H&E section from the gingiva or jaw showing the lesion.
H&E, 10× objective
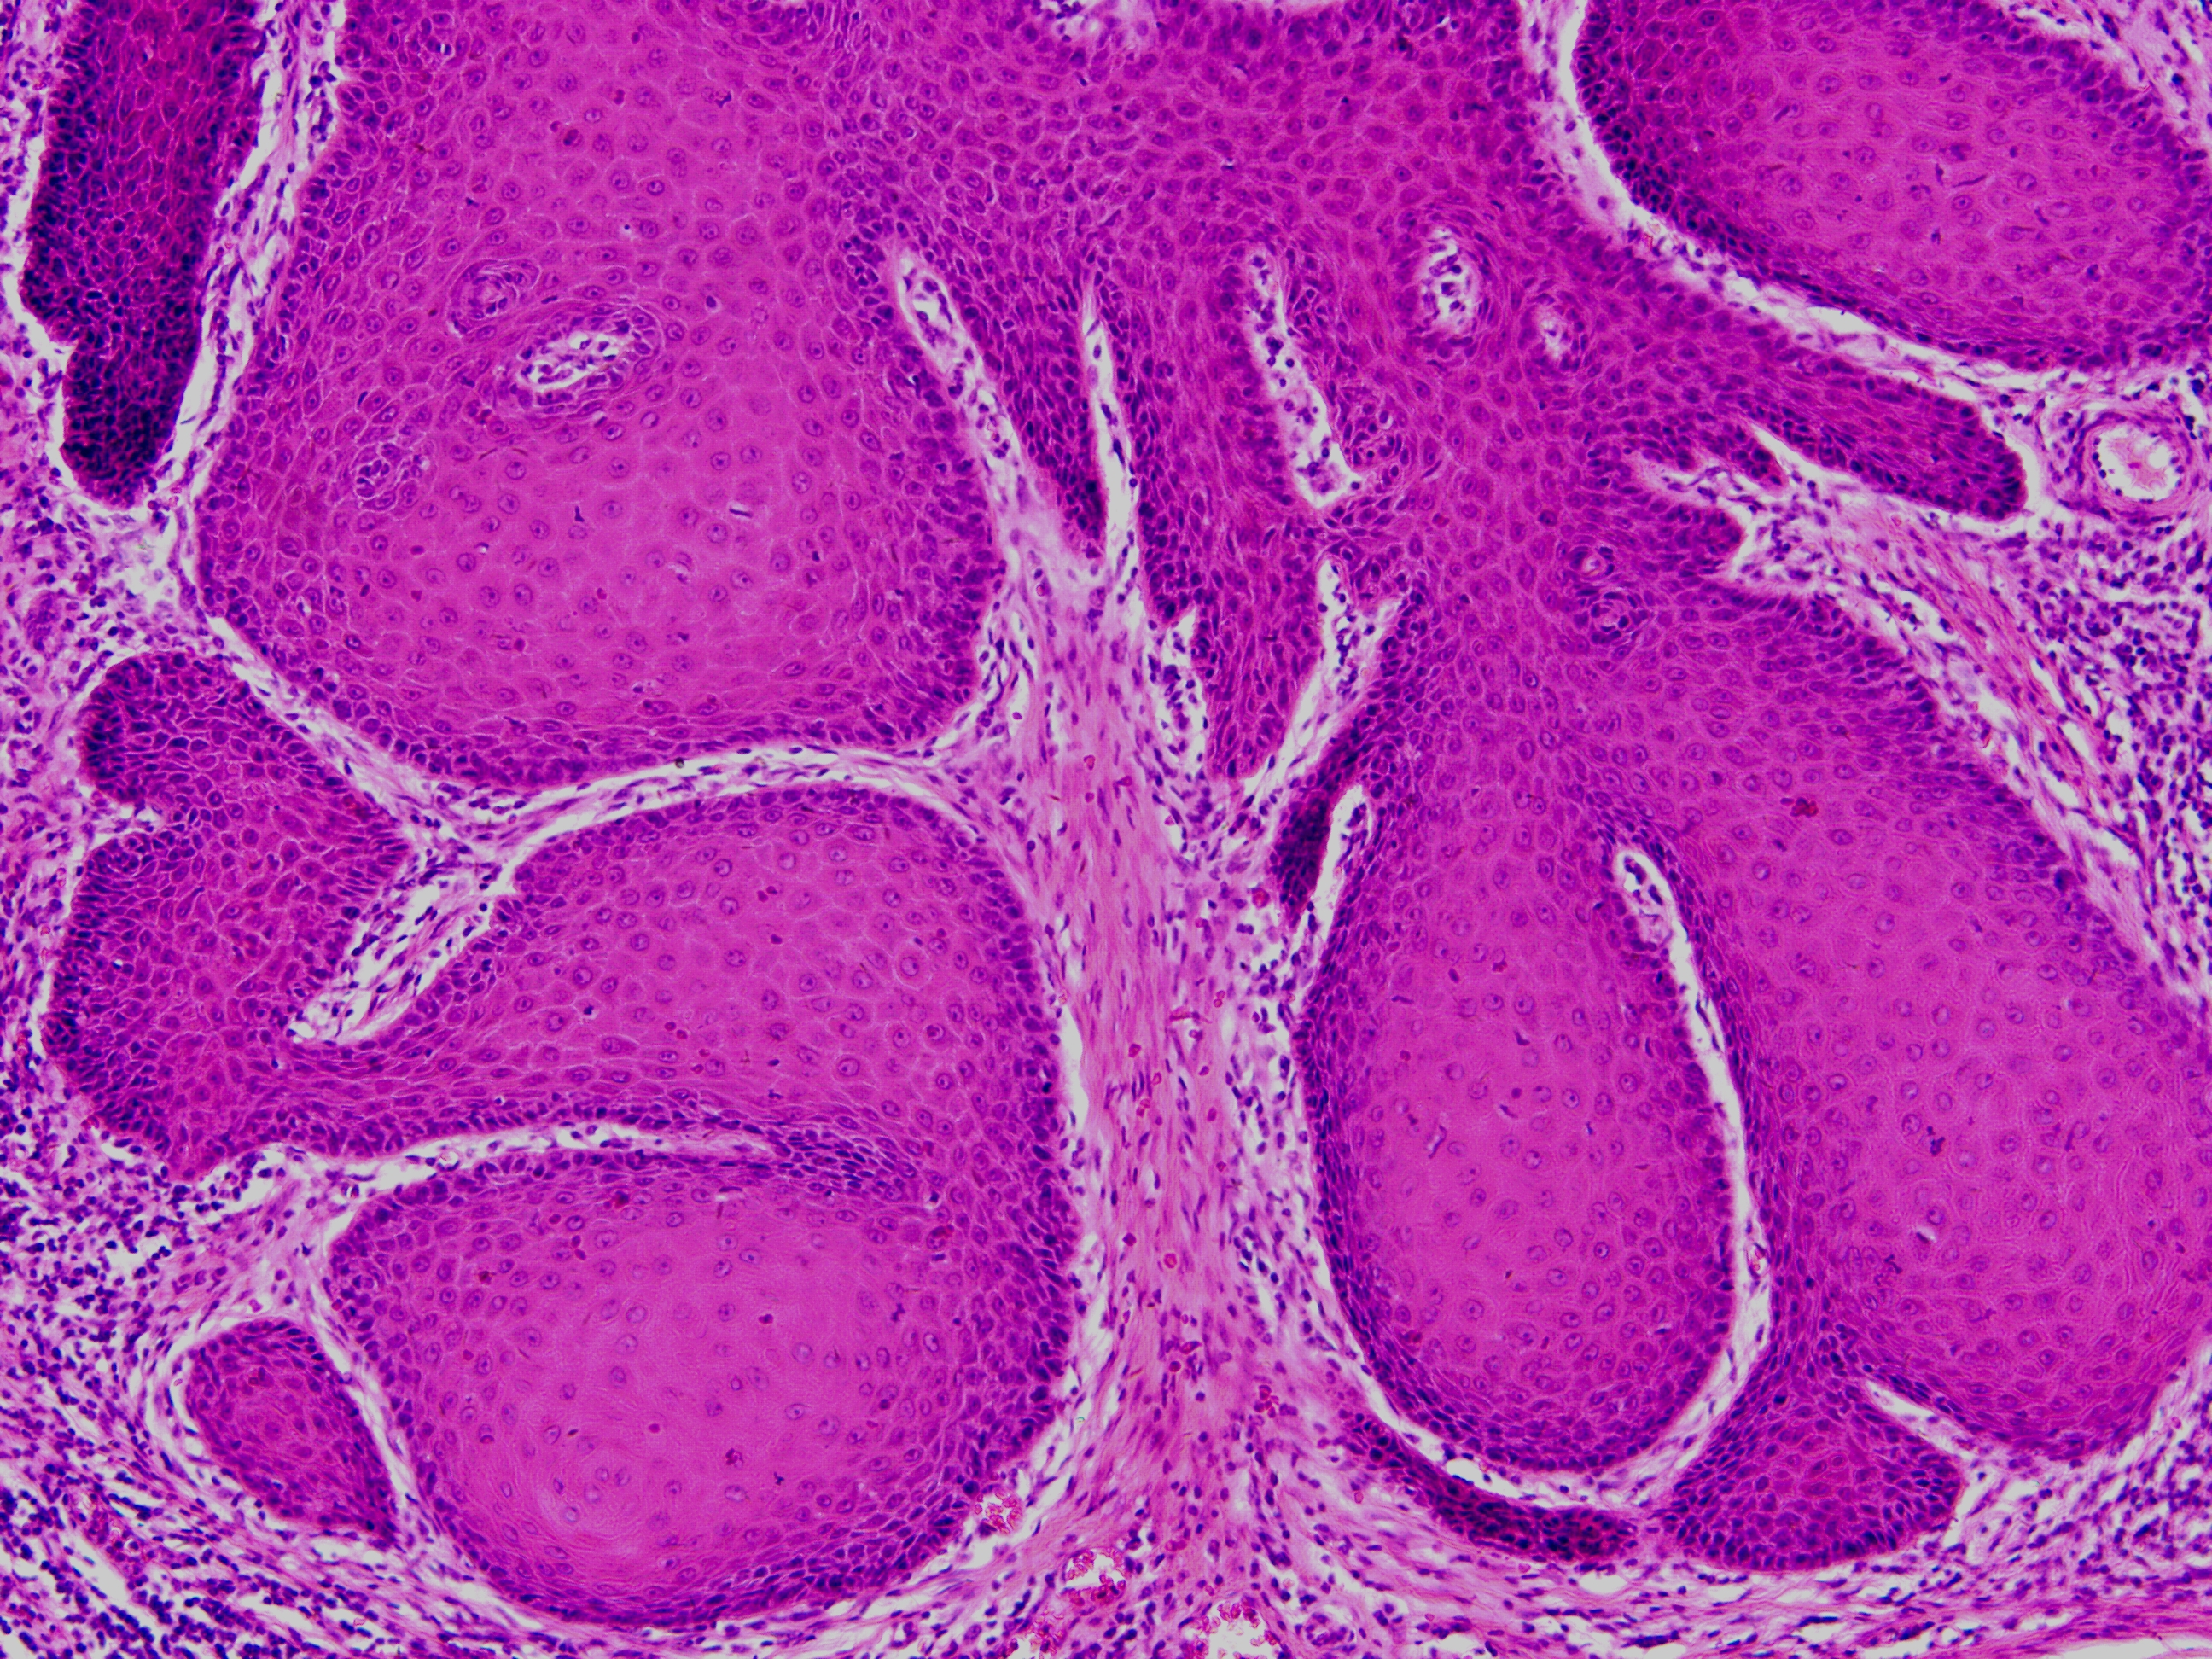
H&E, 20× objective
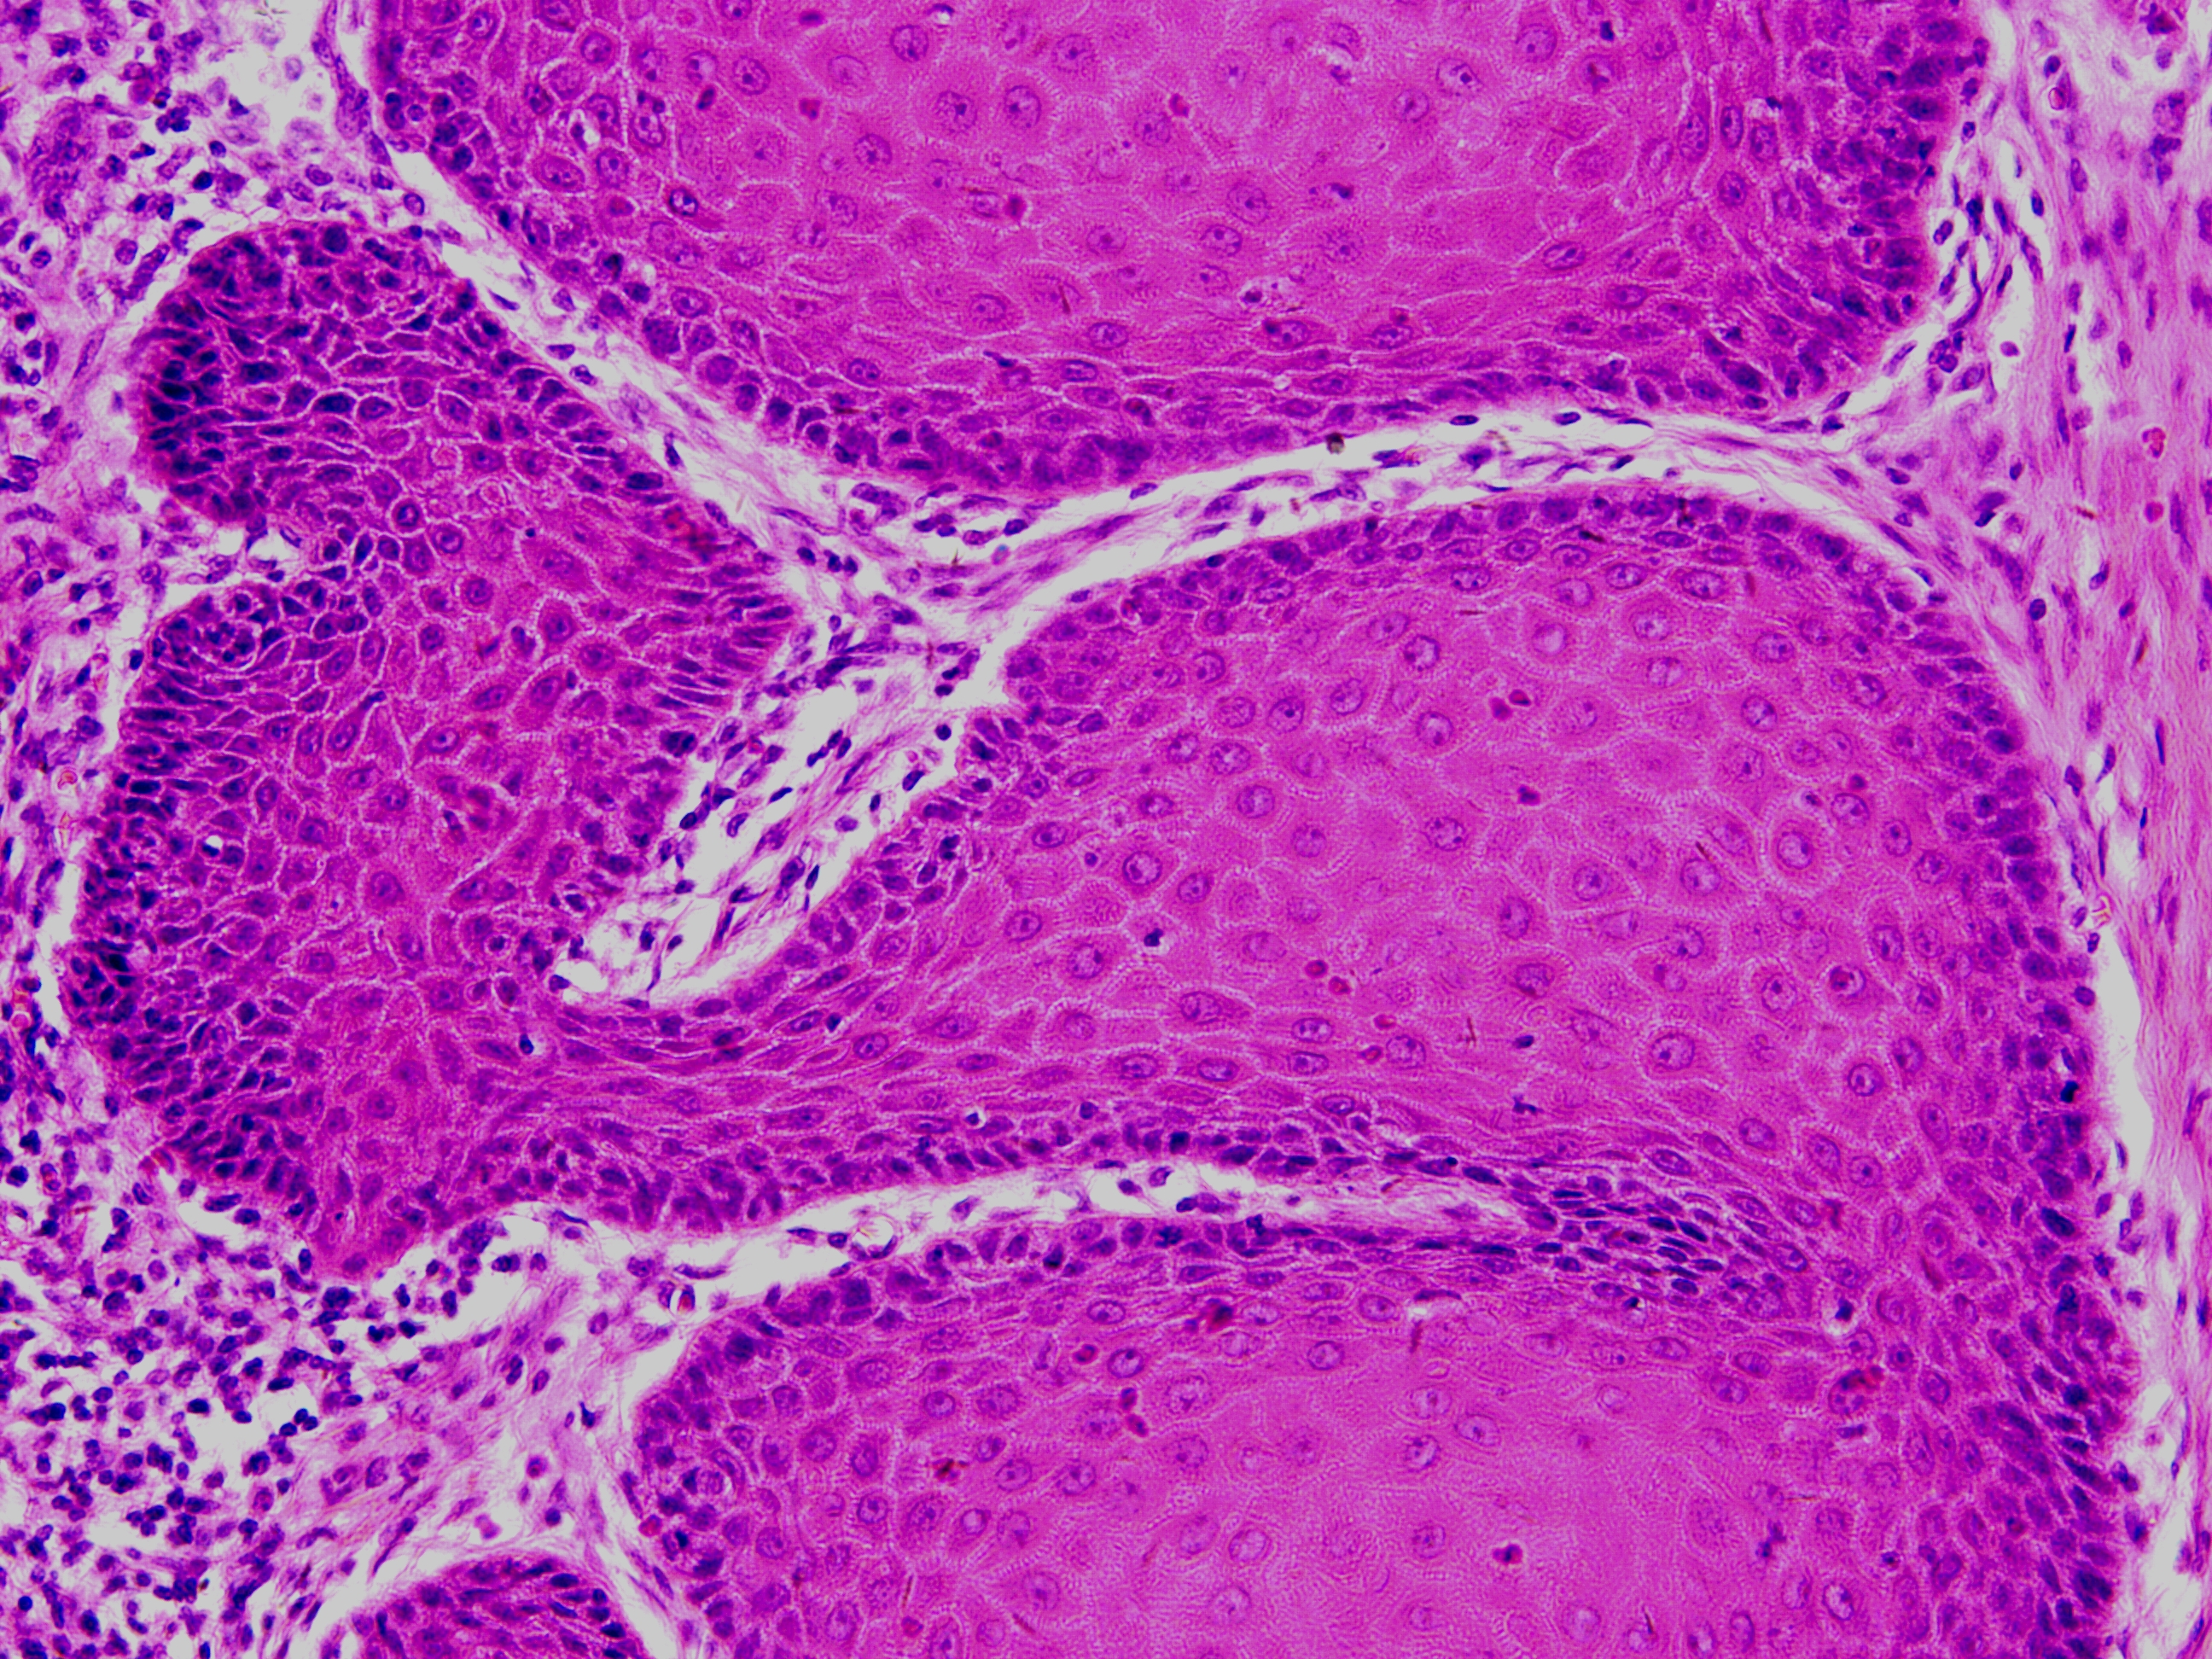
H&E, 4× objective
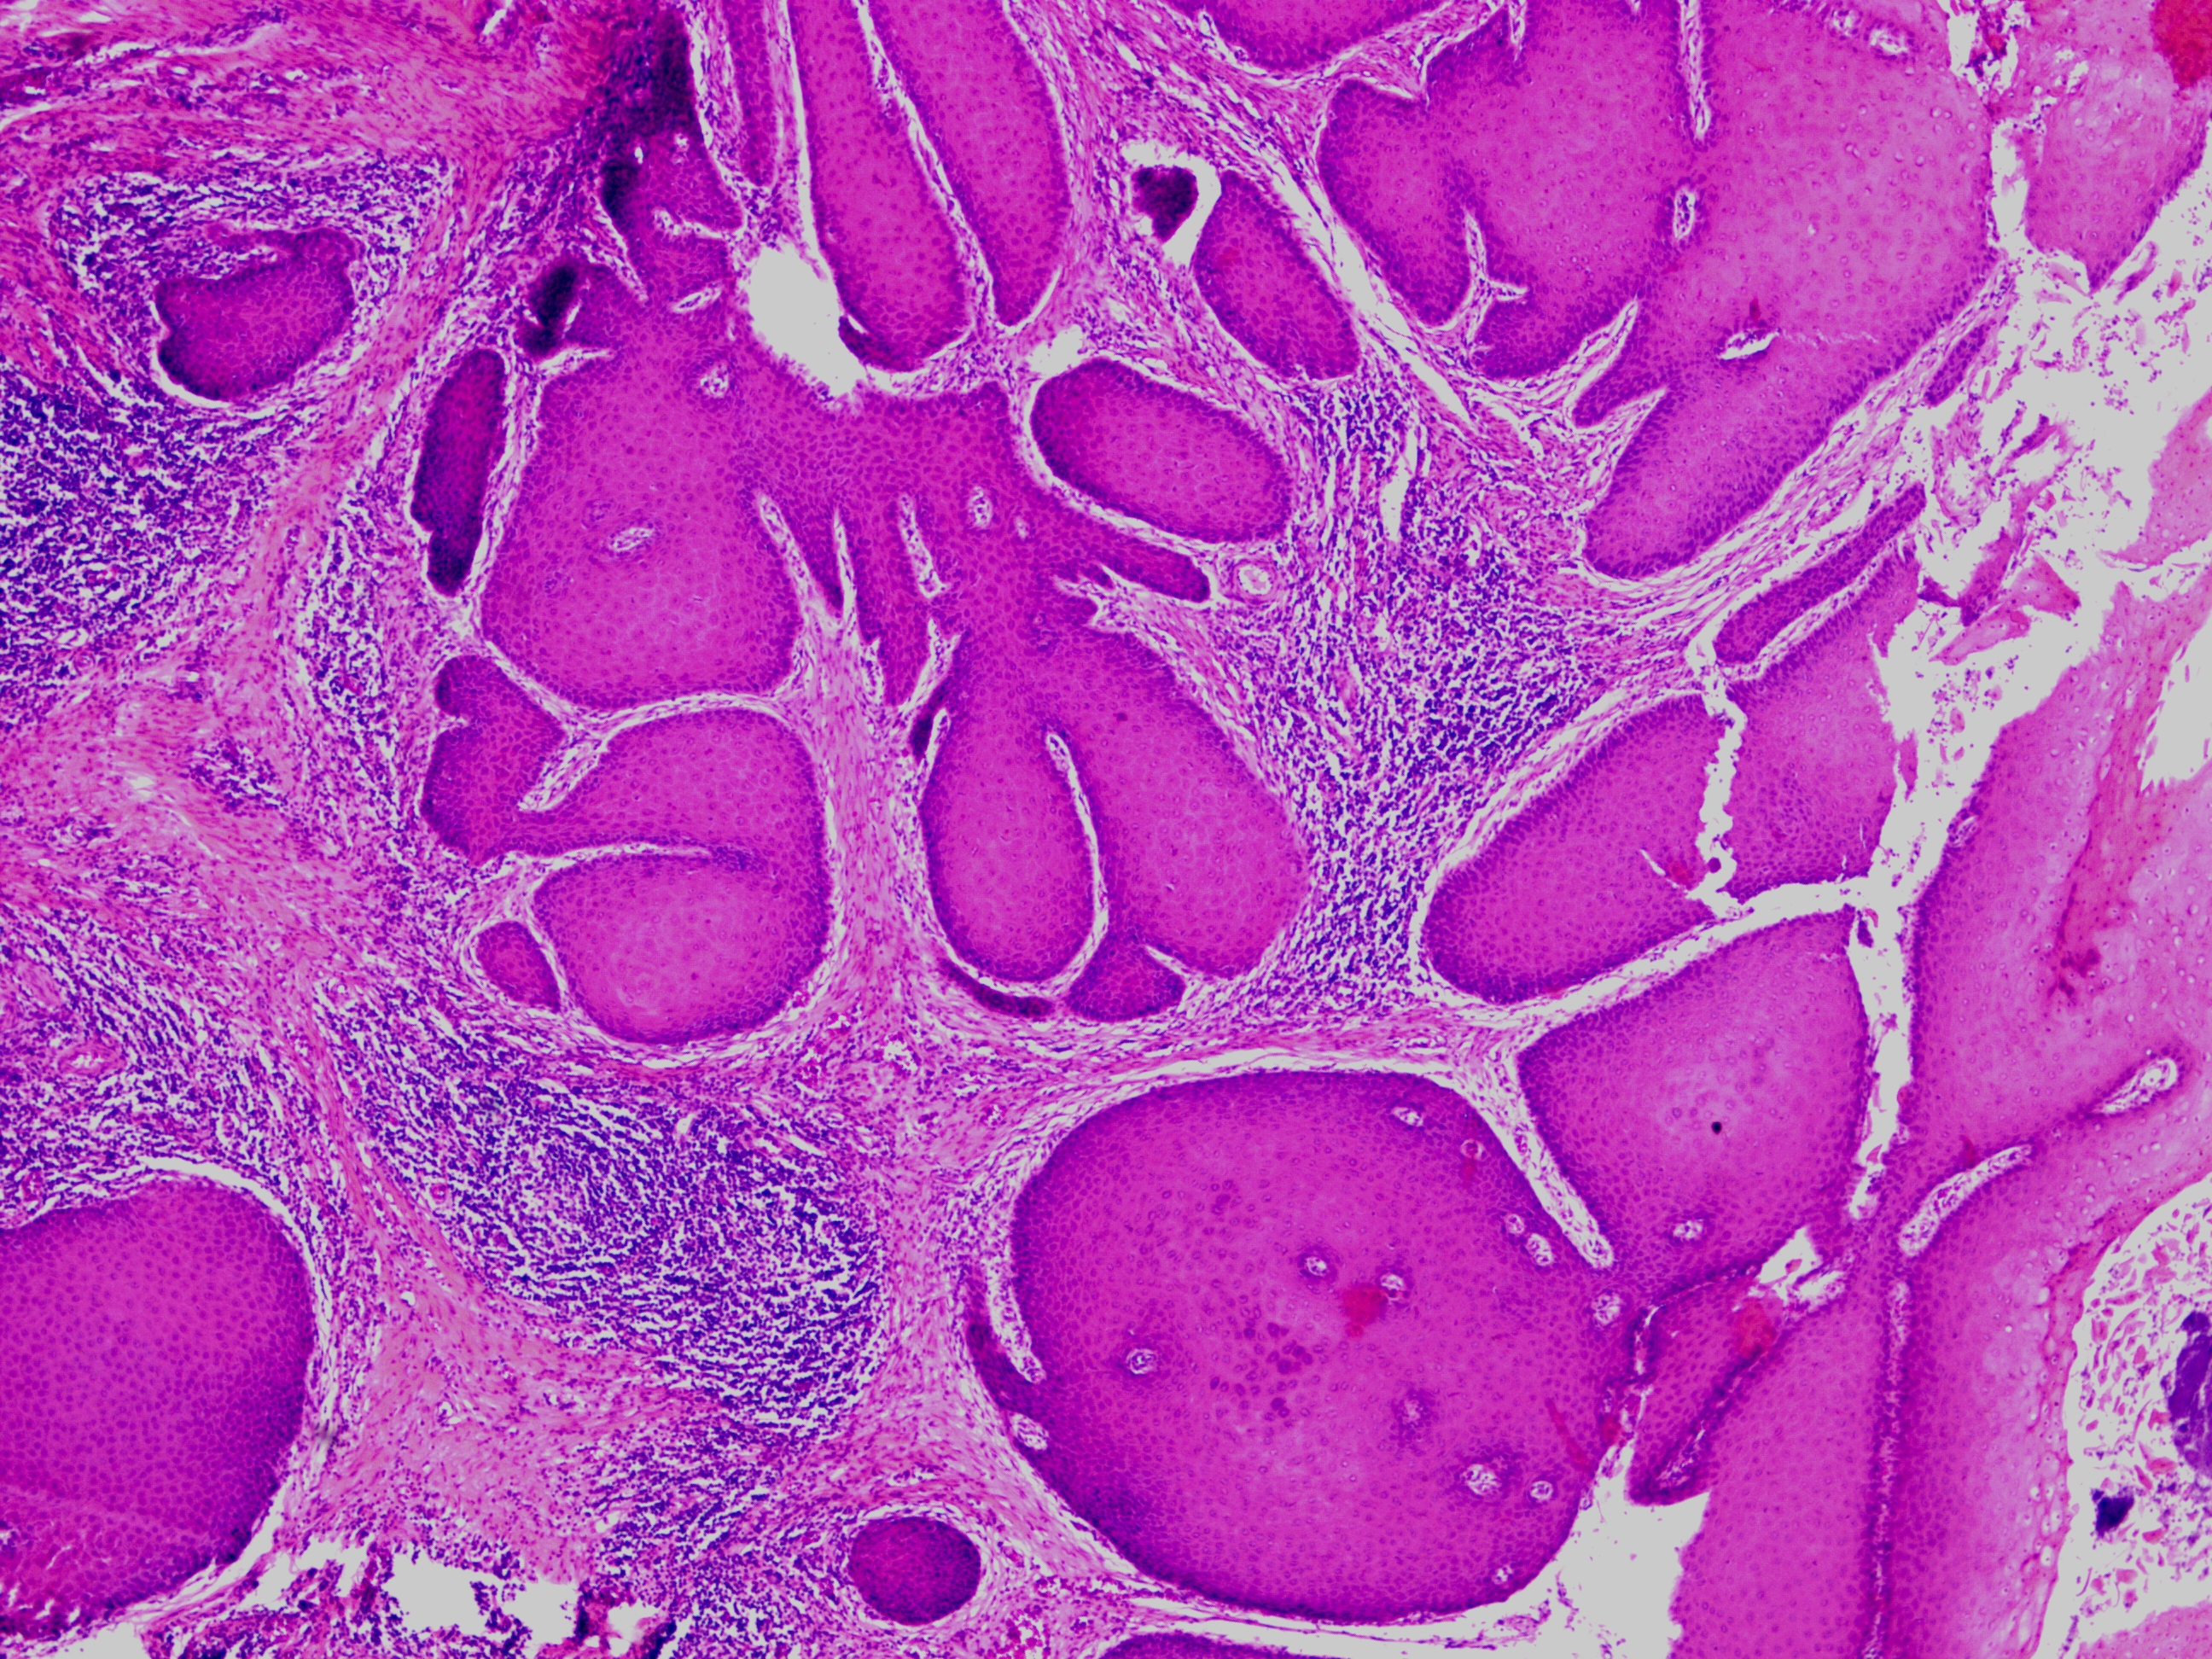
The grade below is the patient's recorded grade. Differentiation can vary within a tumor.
Diagnosis: oral squamous cell carcinoma
Differentiation: well differentiated